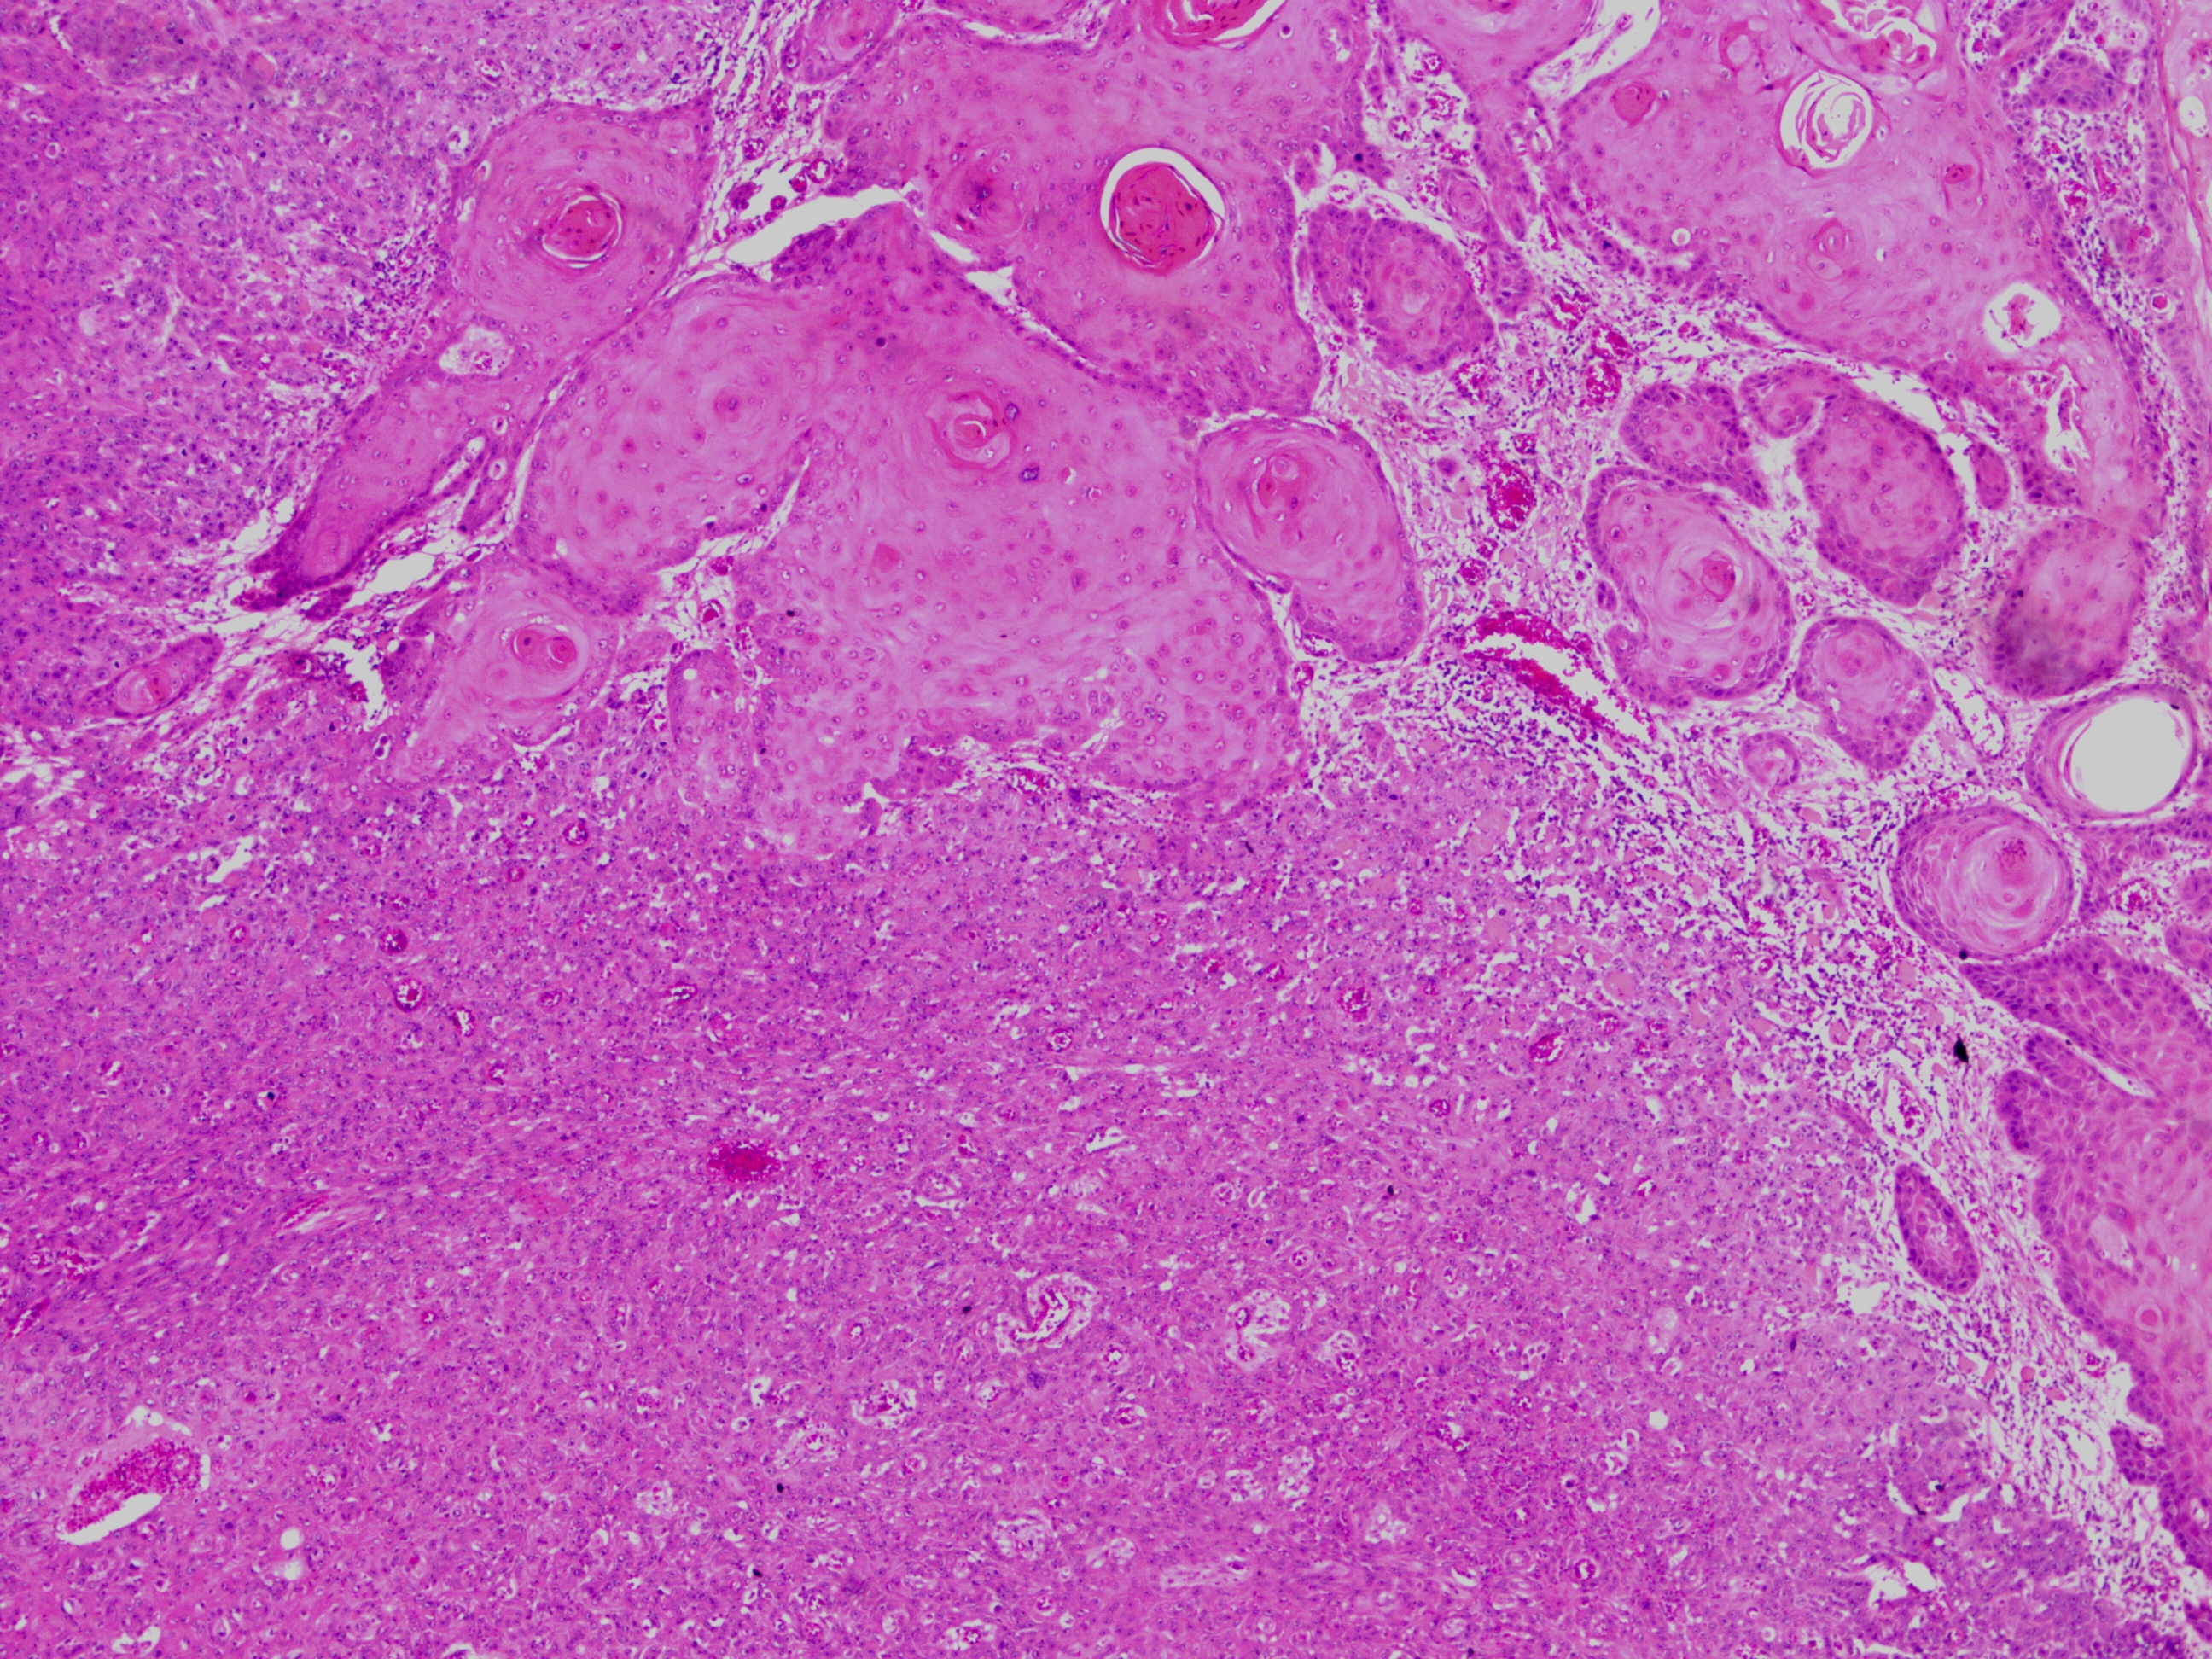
Above: 4× objective.
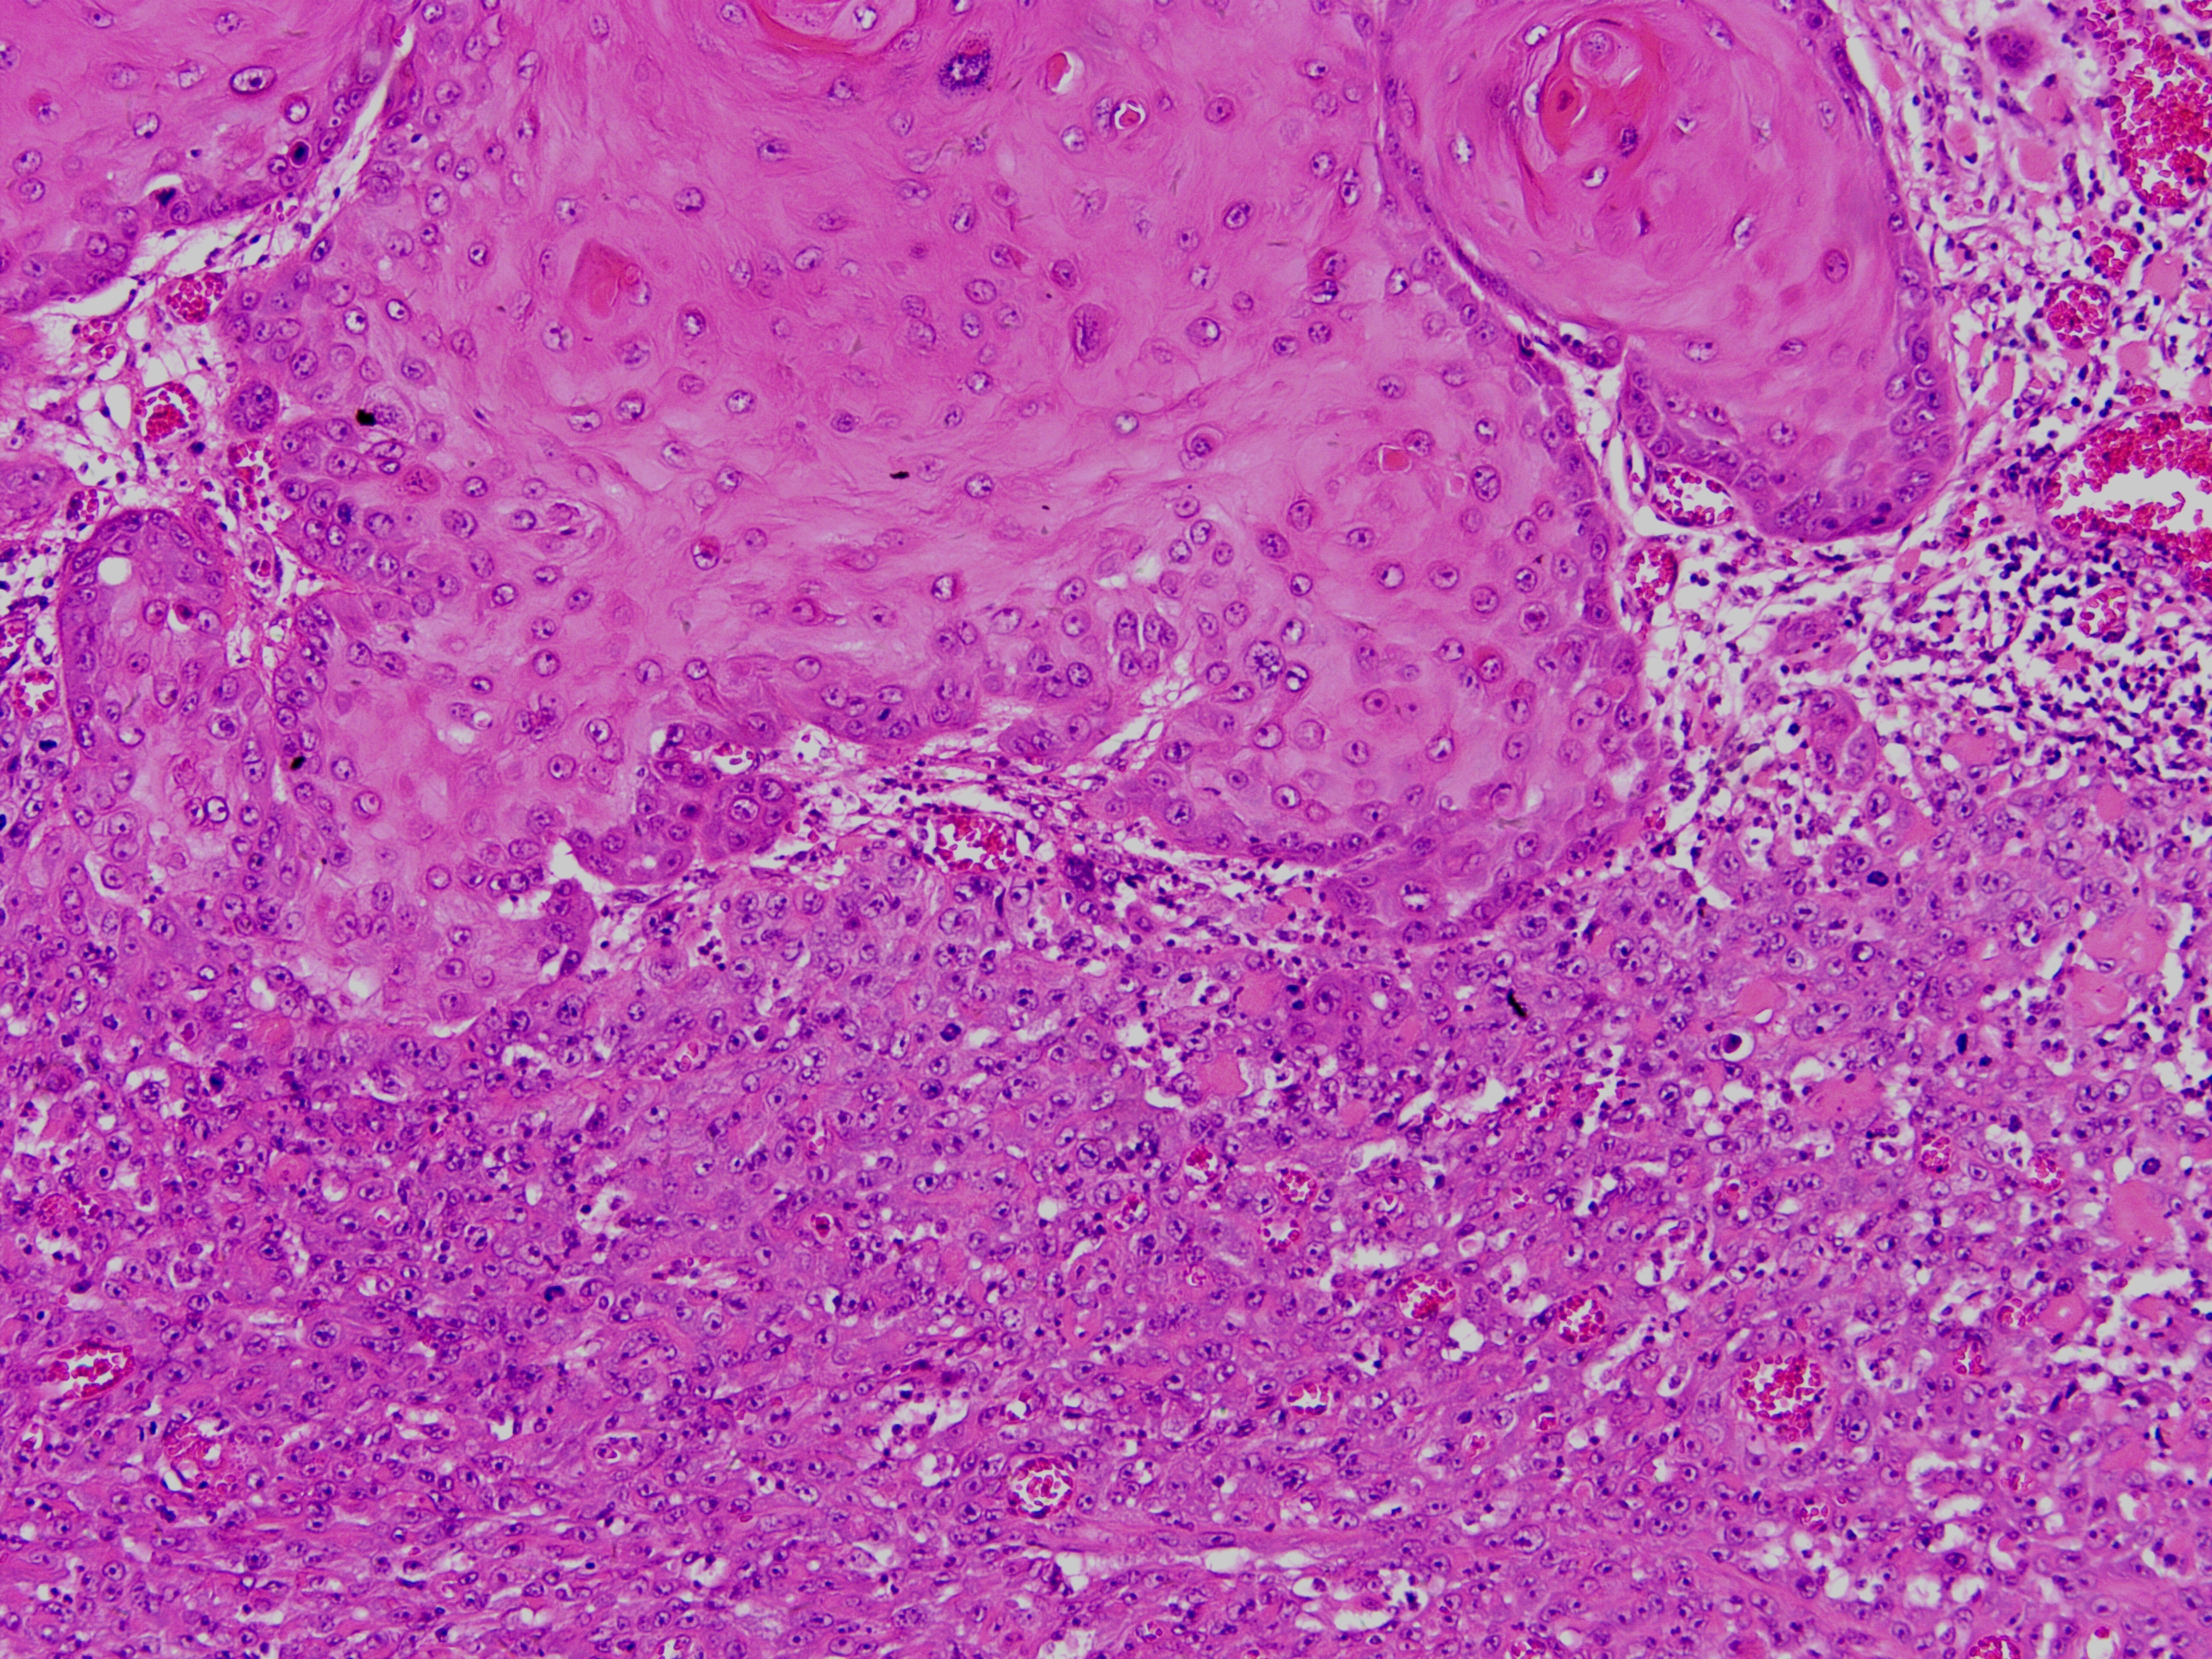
Above: 10× objective.
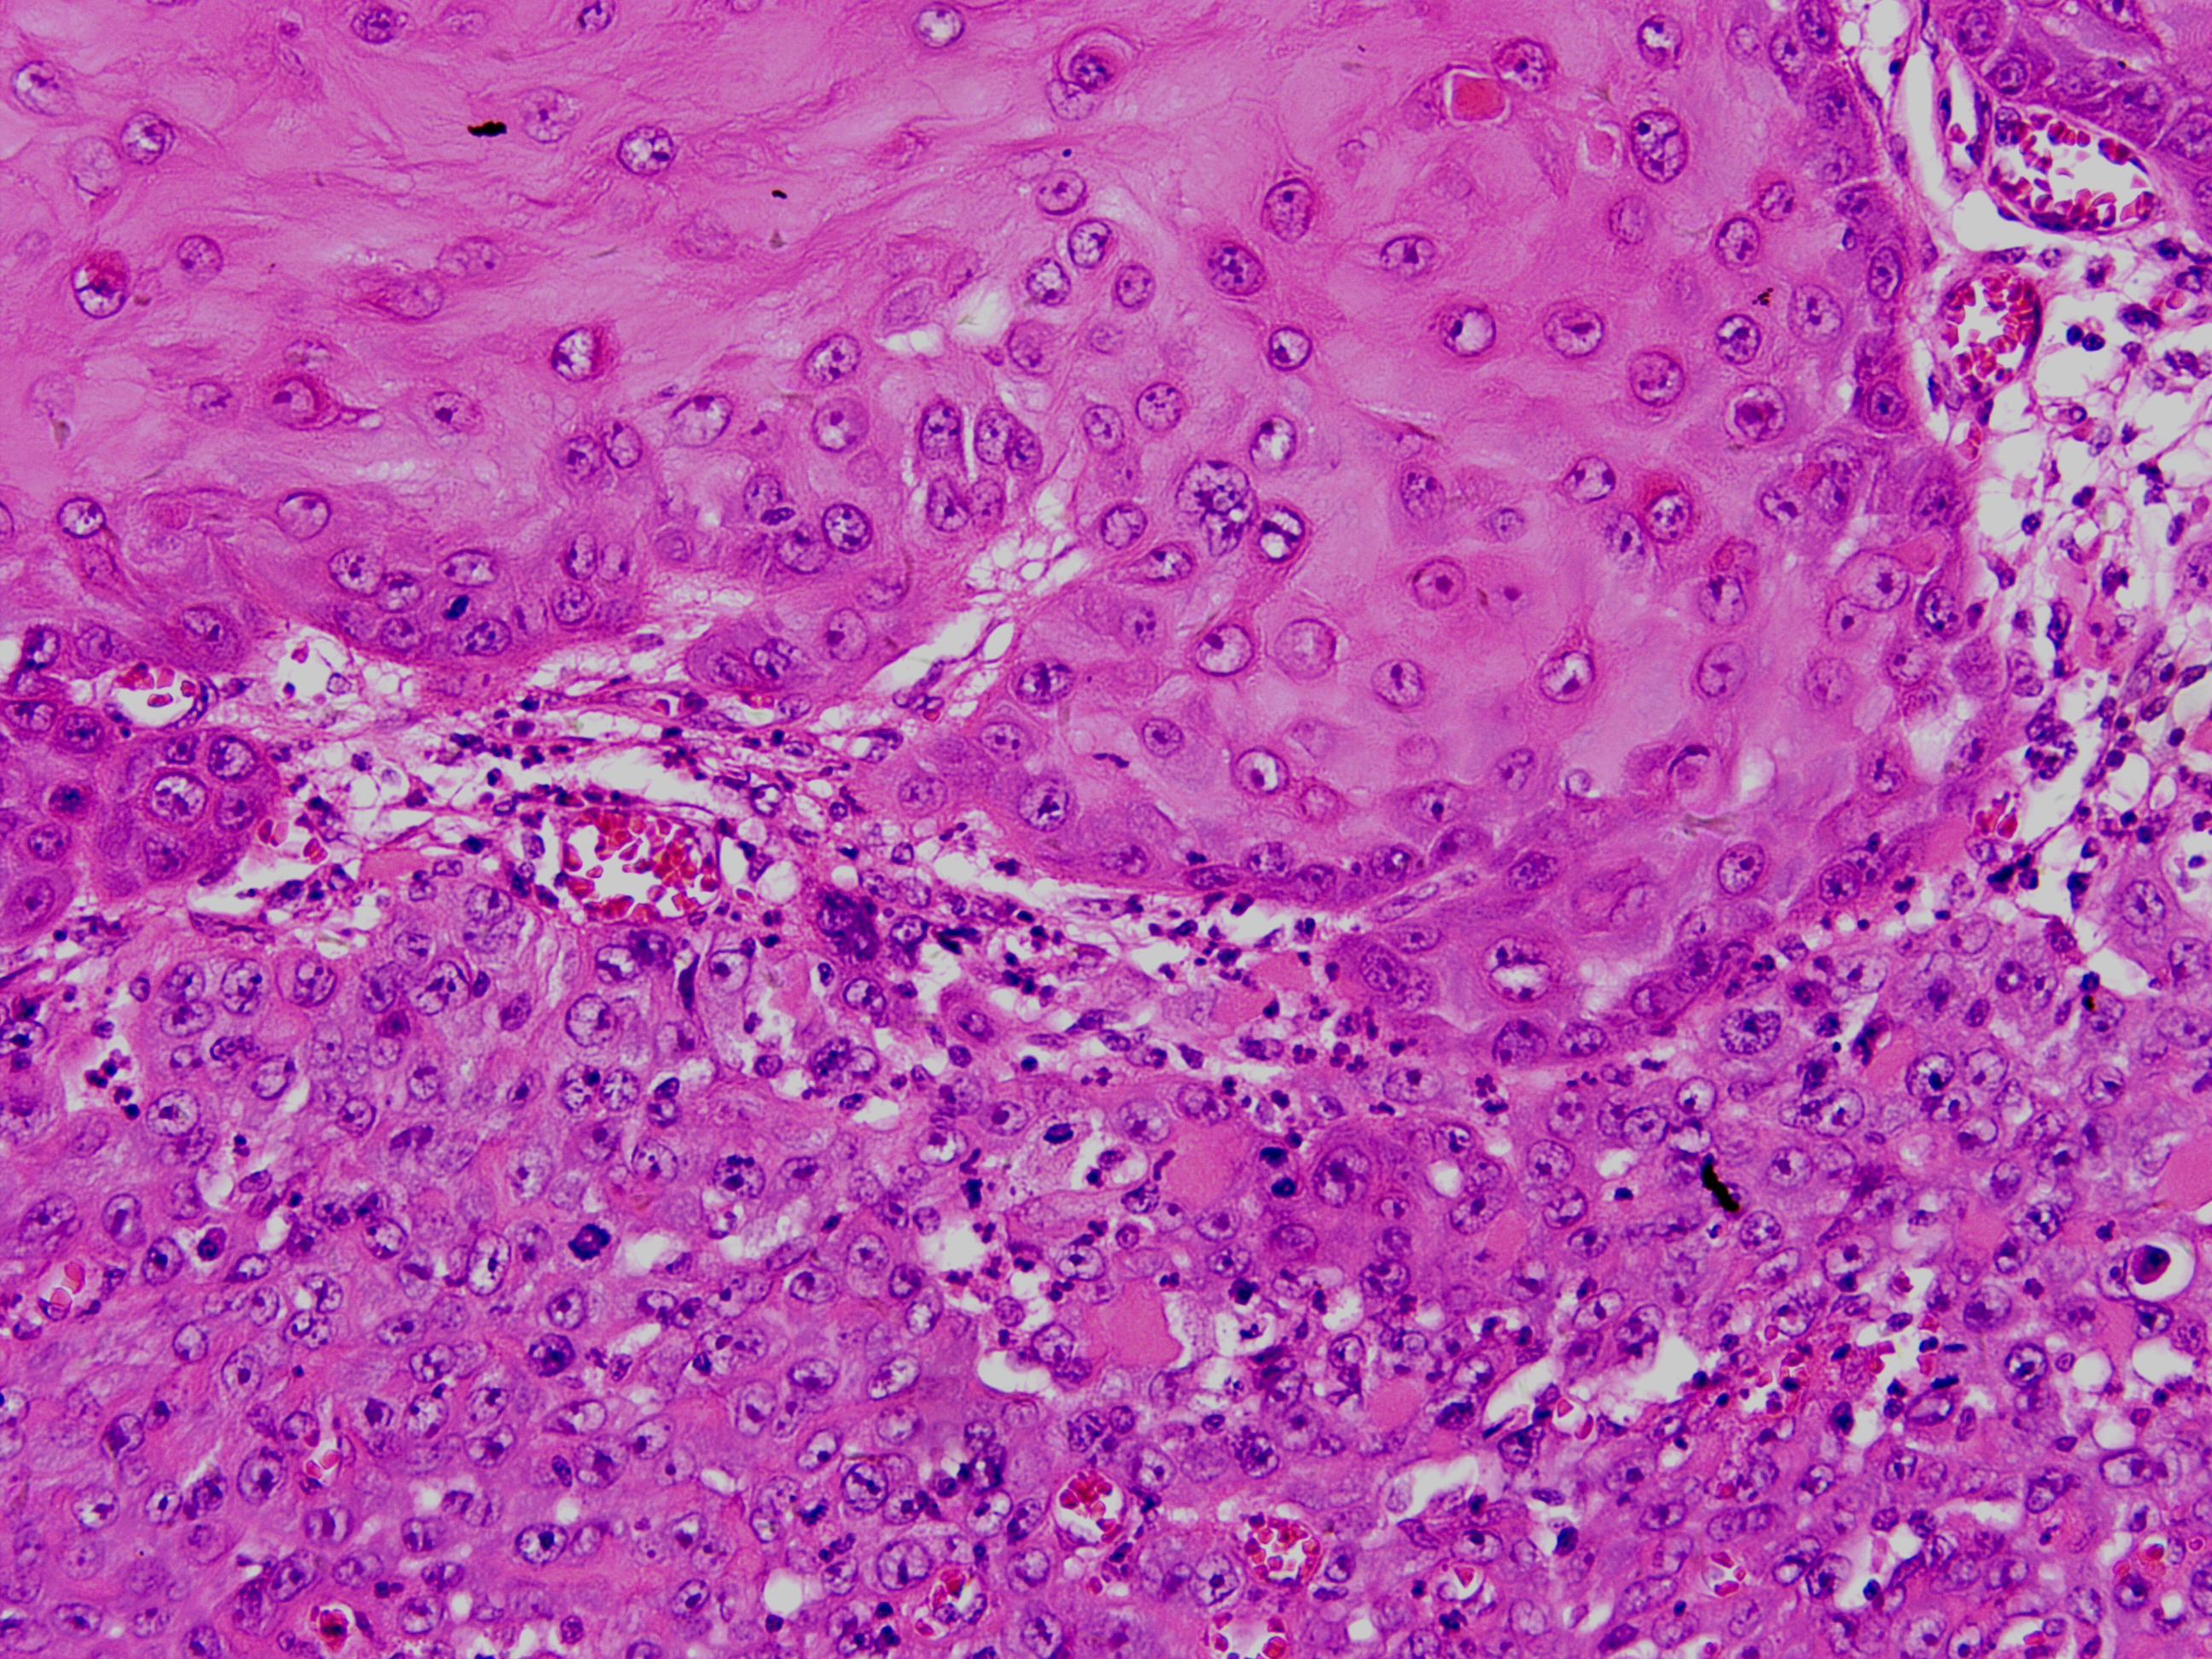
Above: 20× objective.
Hematoxylin and eosin section from the gingiva or jaw, with the central part of the tumor photographed through the microscope.
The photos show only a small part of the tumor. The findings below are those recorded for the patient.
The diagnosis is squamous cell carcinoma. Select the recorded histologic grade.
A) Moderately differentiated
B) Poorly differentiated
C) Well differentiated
Answer: A) Moderately differentiated.
Recorded findings include perineural invasion. There is no record of vascular invasion. The surgical margin was recorded as clear of tumor.